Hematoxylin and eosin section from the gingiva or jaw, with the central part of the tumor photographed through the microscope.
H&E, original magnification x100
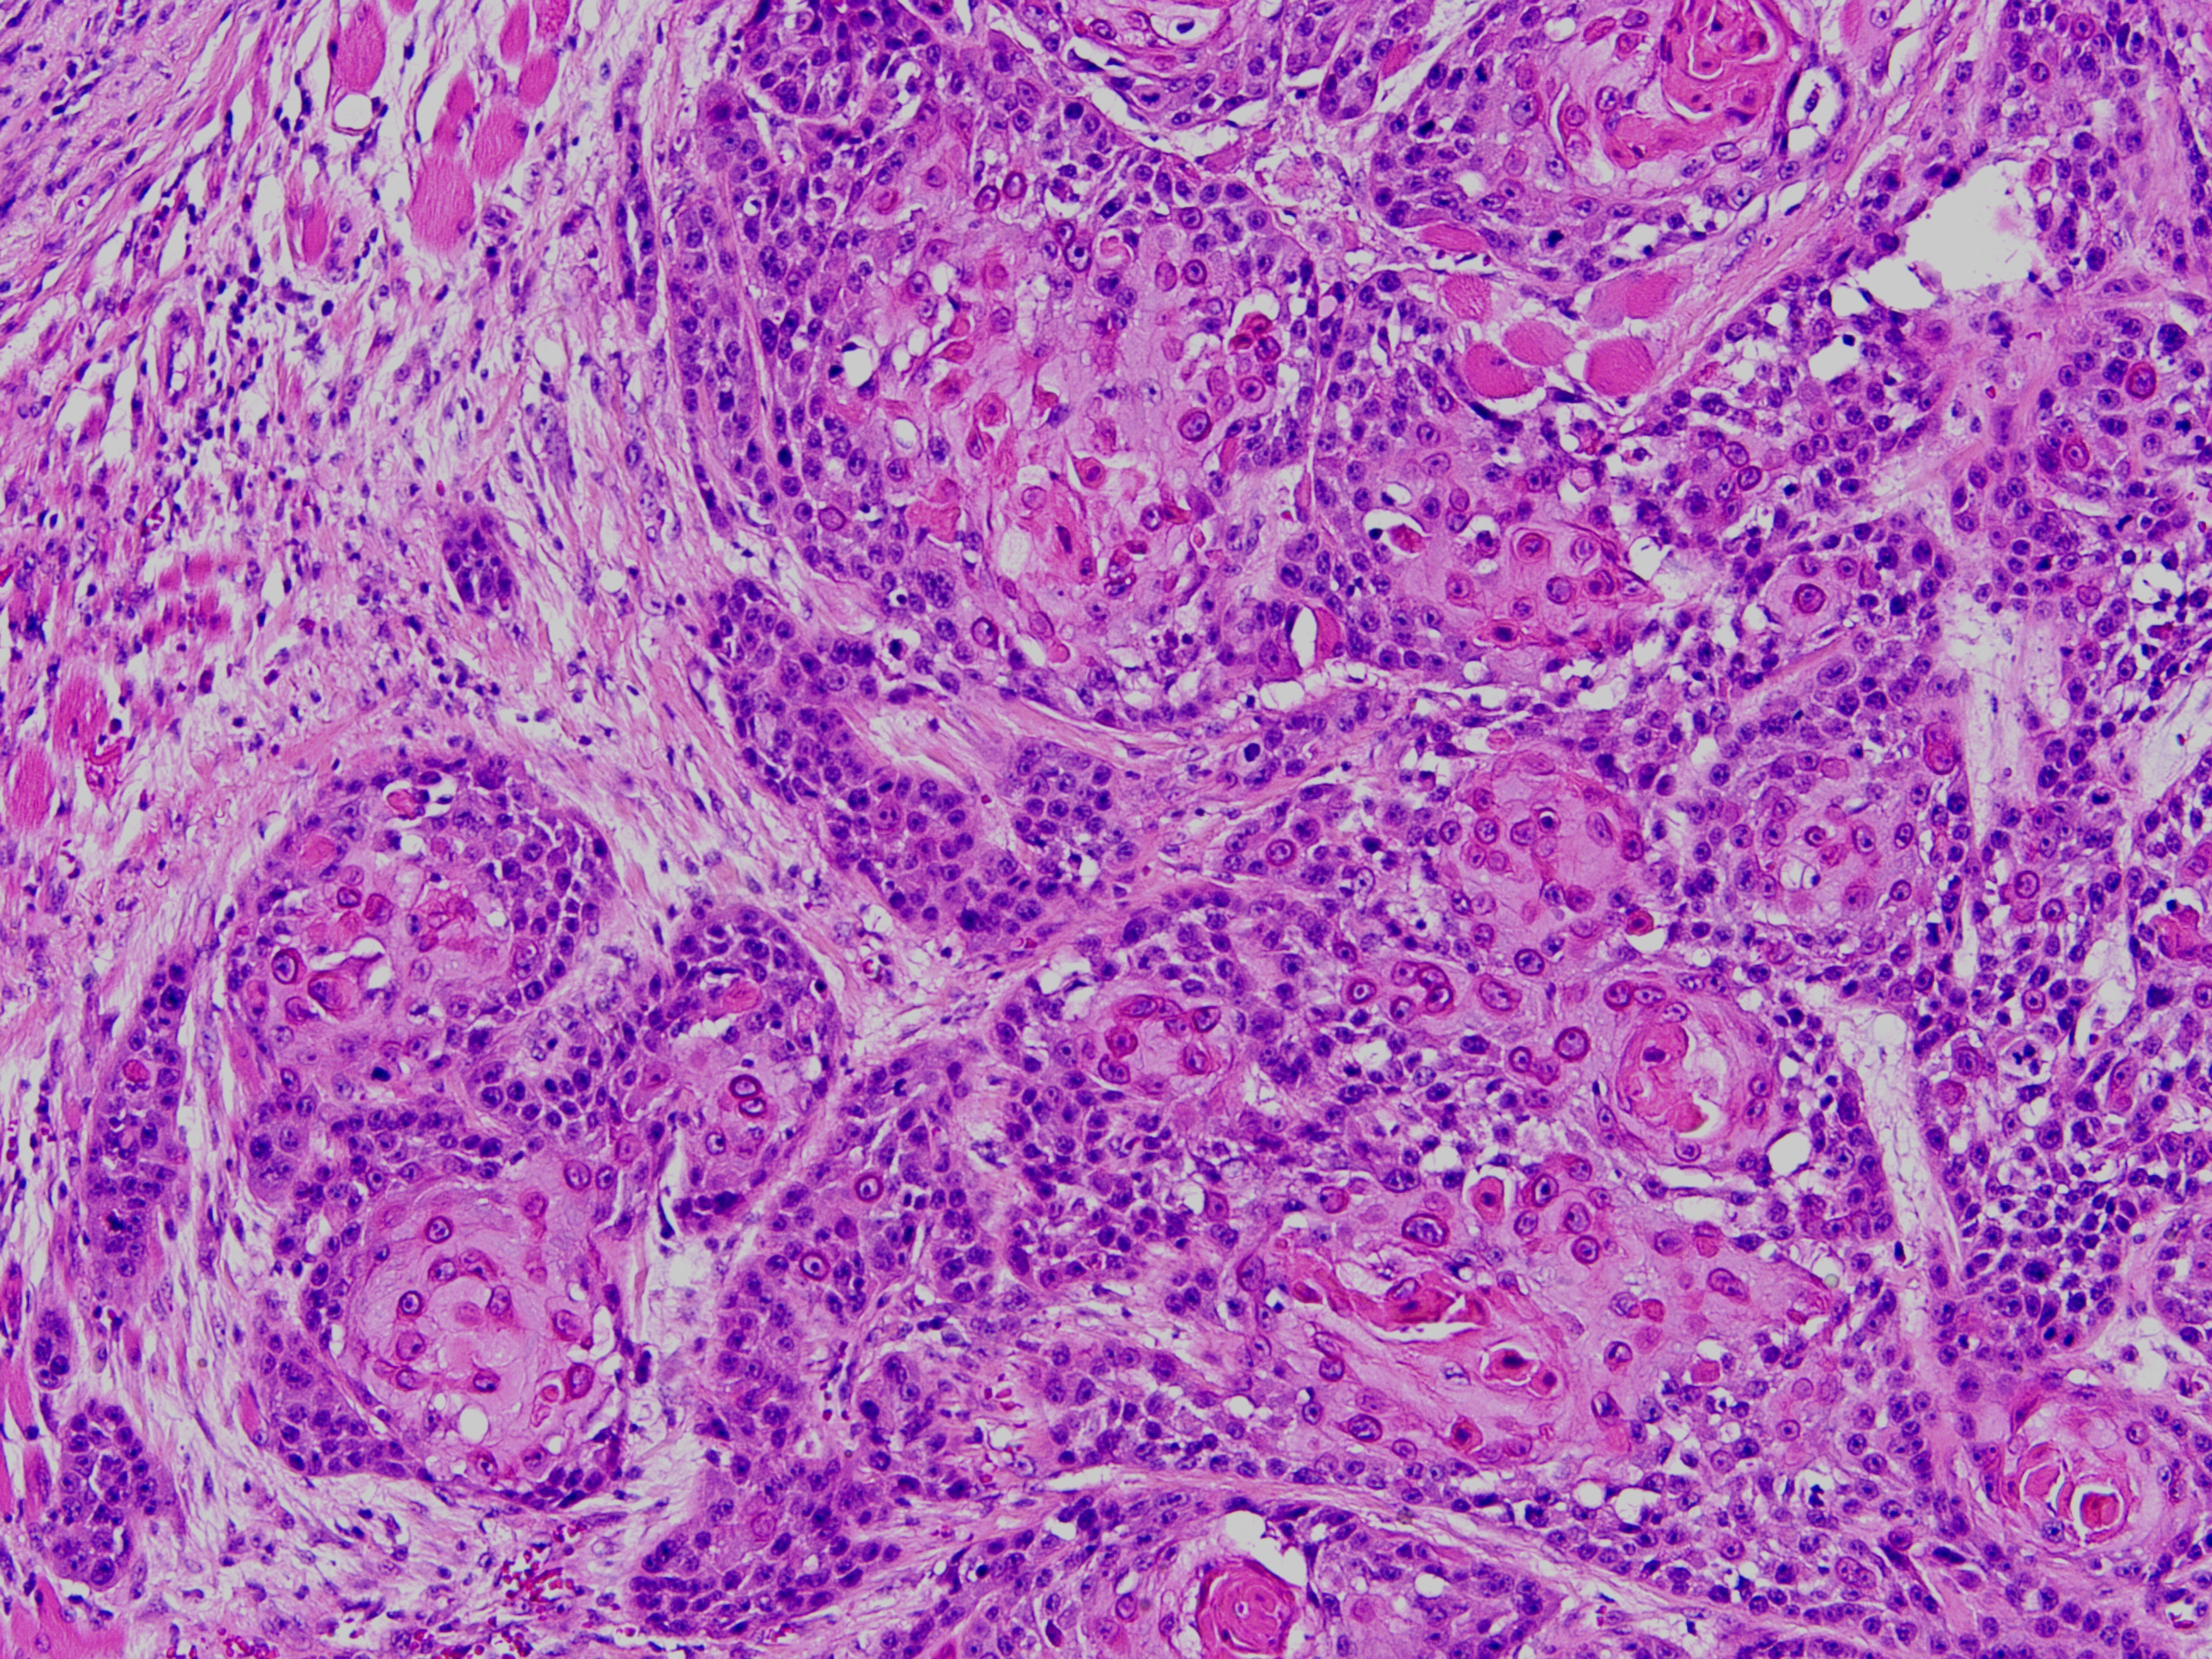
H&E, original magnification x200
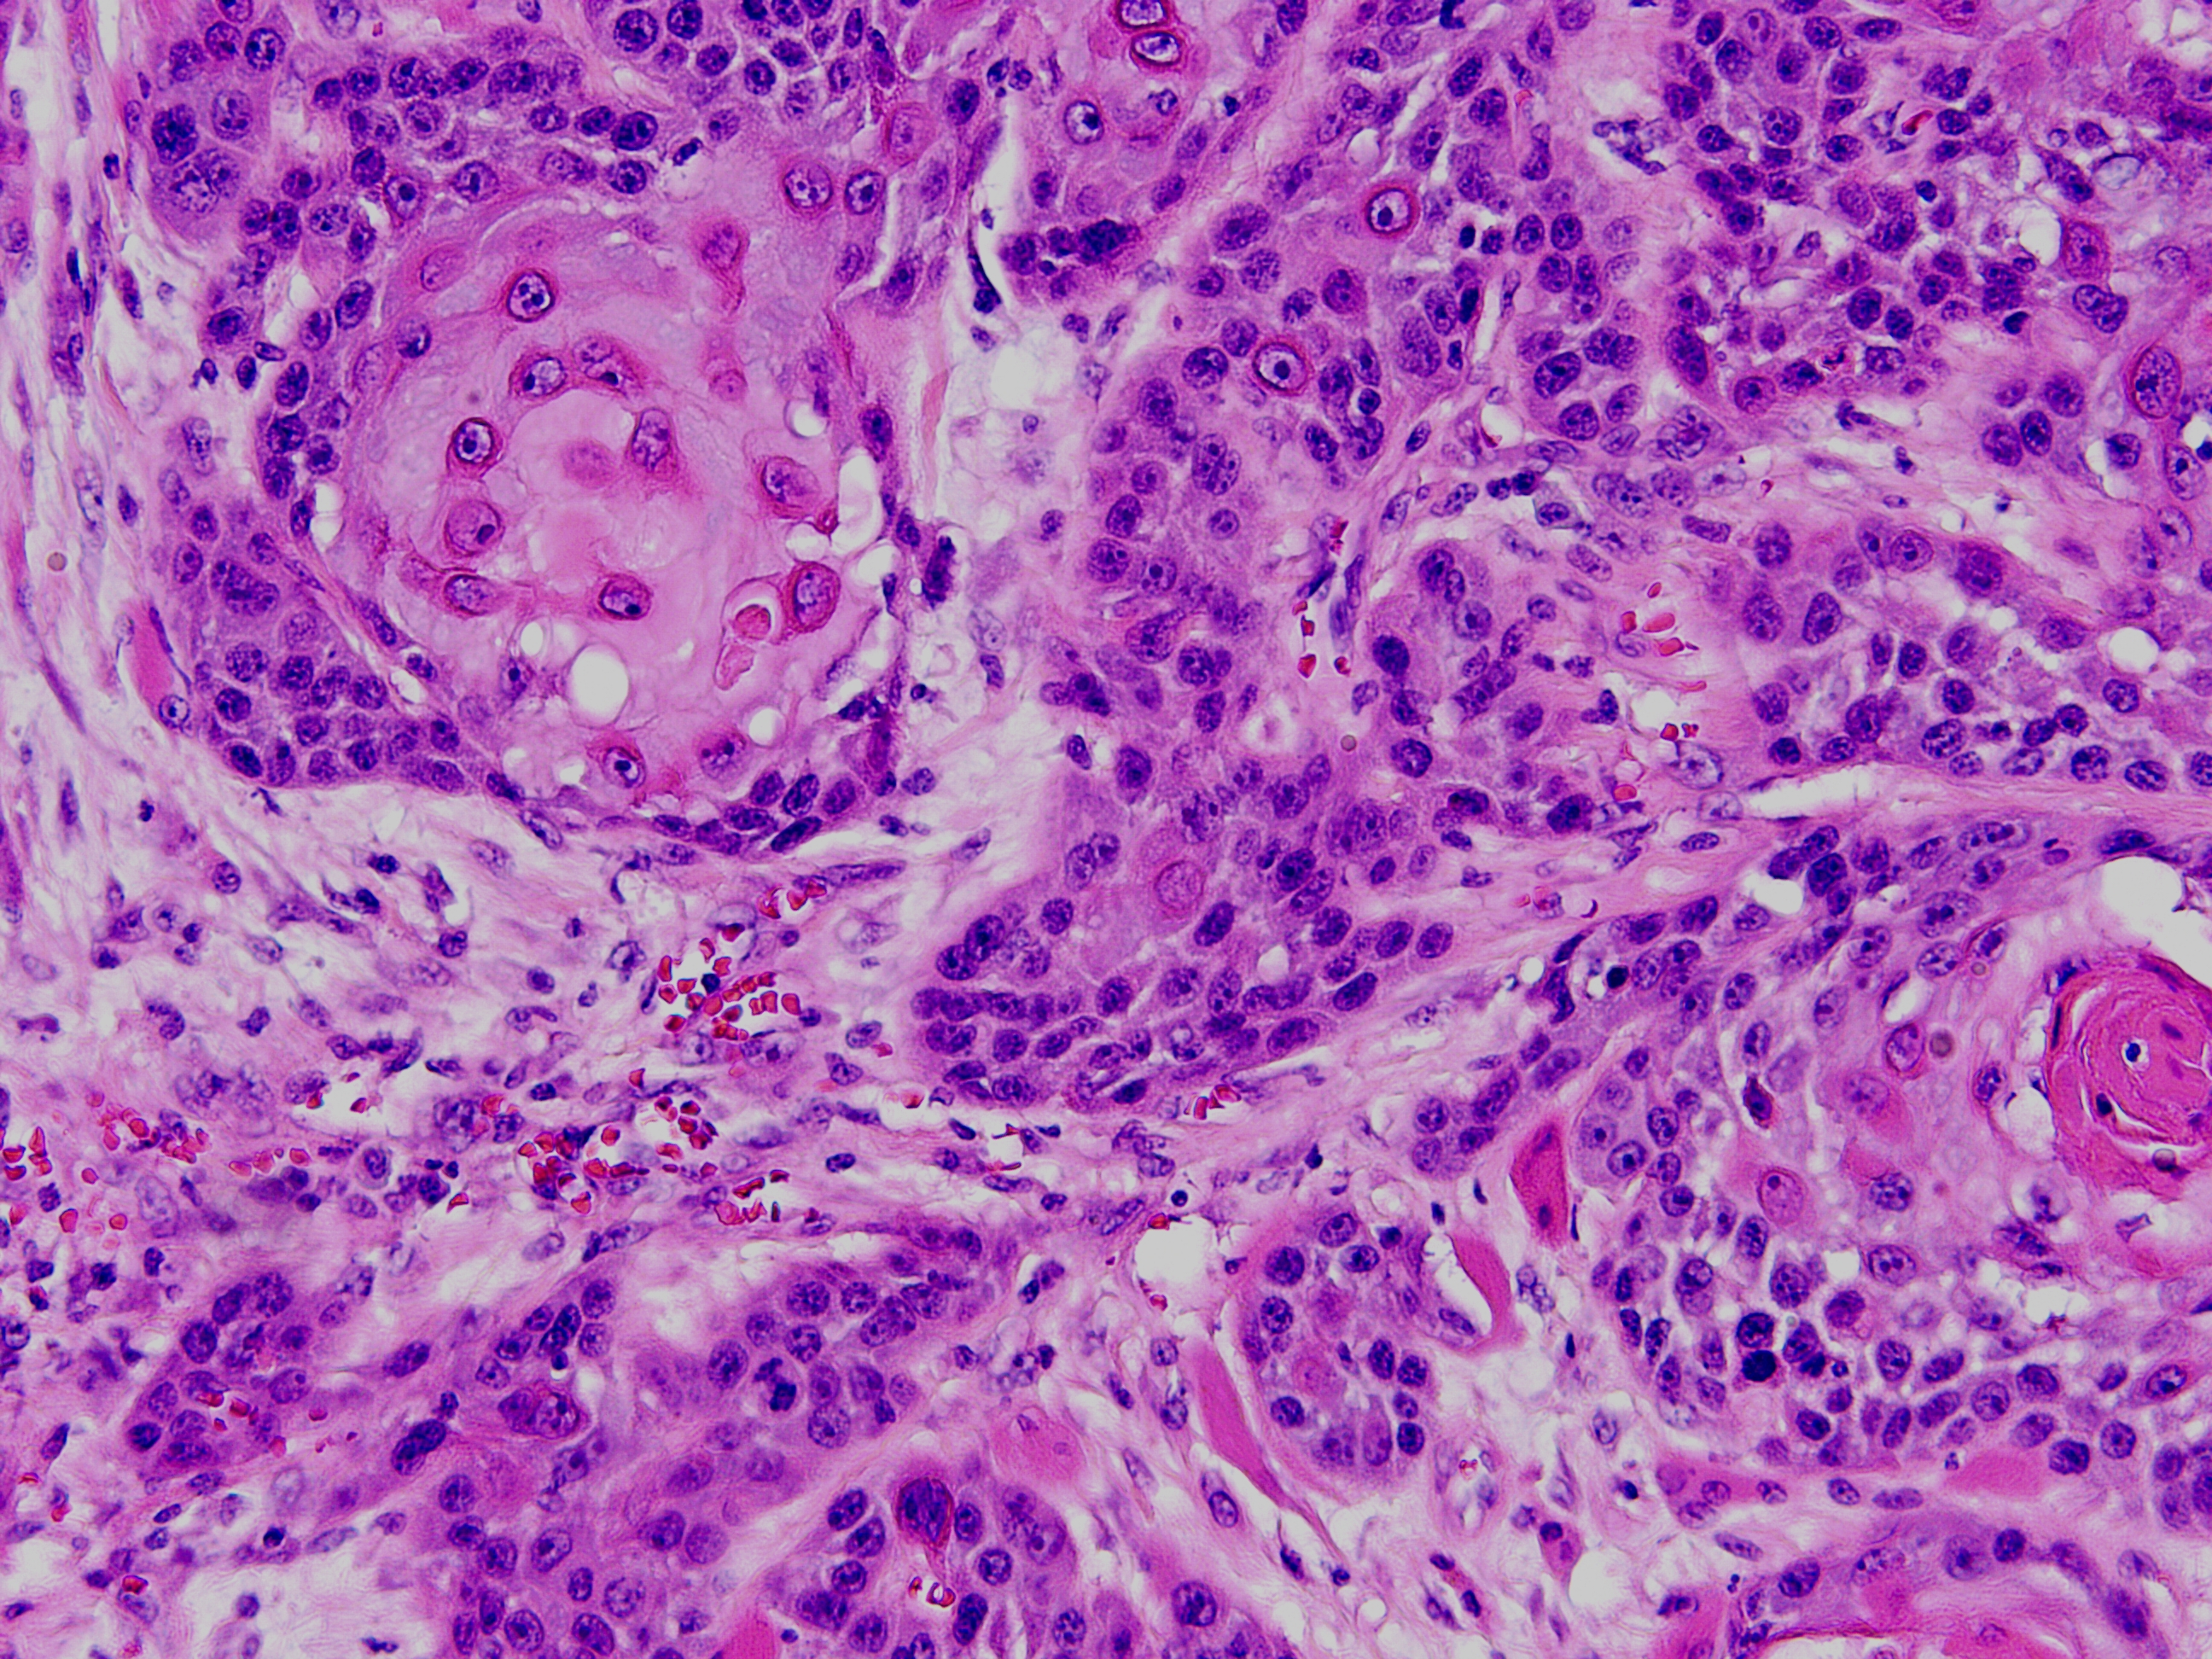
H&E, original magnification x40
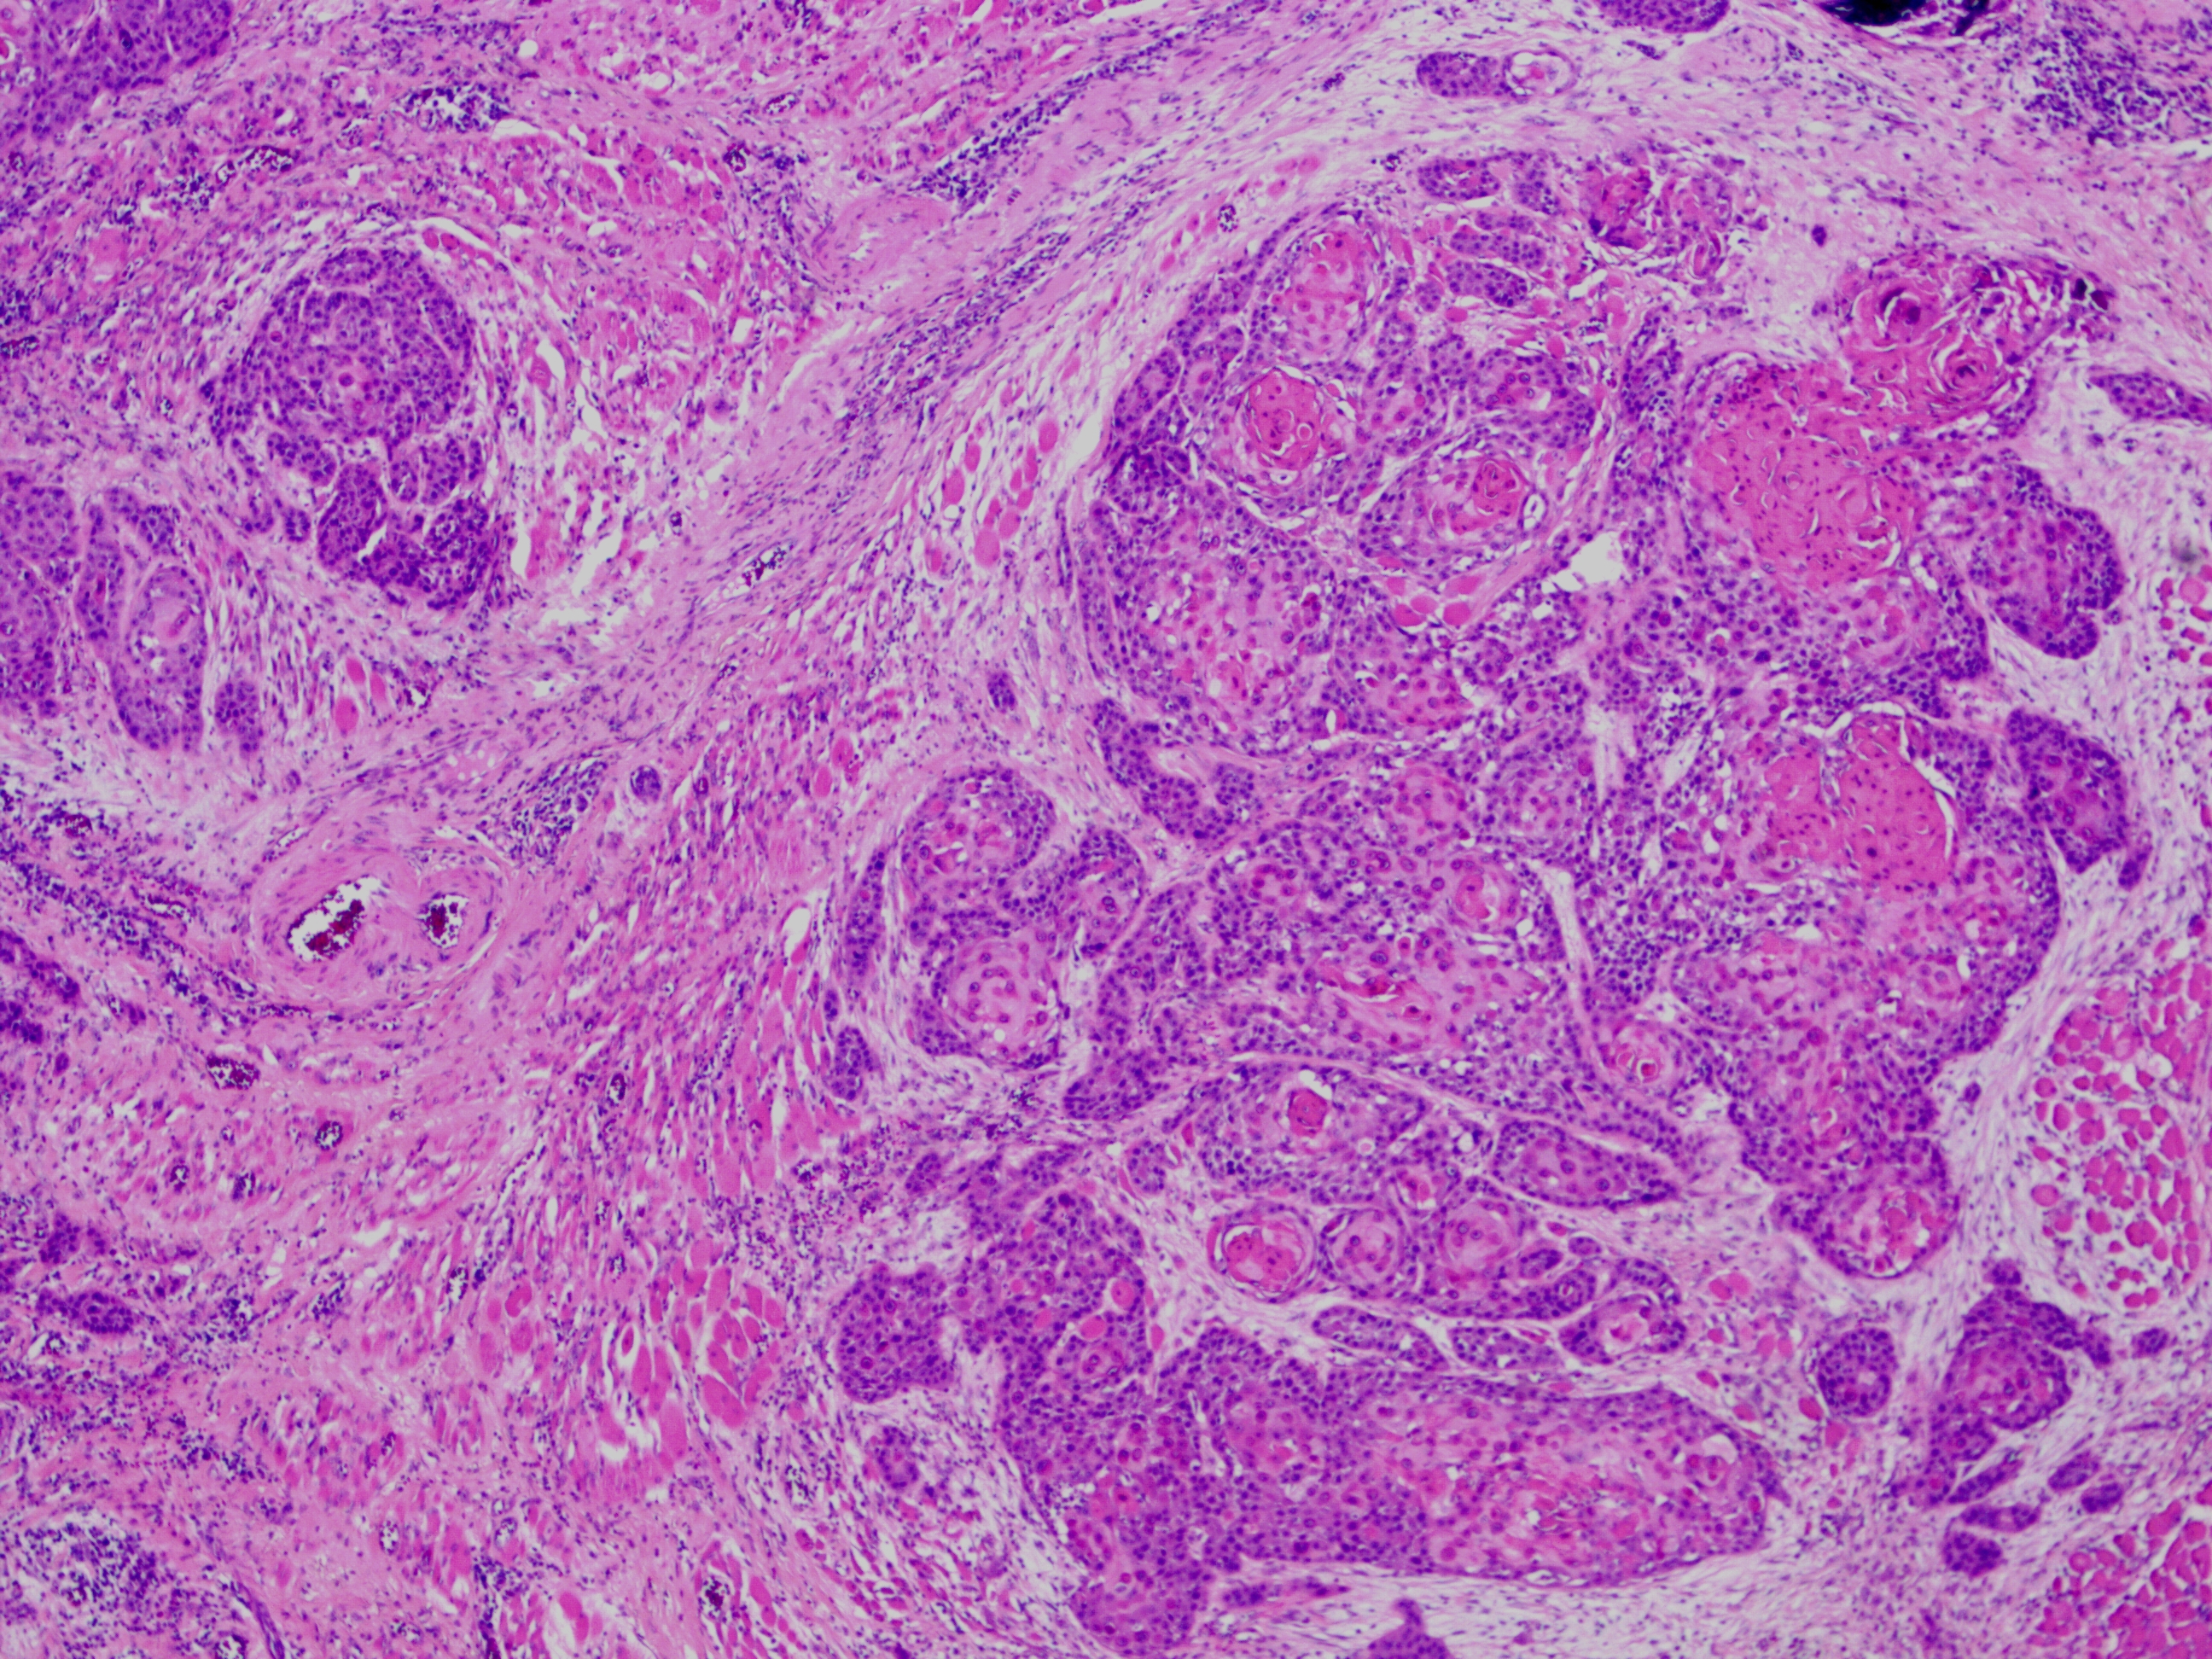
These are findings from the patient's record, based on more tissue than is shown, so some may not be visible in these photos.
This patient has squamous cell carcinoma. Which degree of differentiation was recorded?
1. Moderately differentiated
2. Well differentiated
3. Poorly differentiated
Answer: 1. Moderately differentiated.
There is no record of perineural invasion, vascular invasion or regional lymph node metastasis. The resection margin was negative.